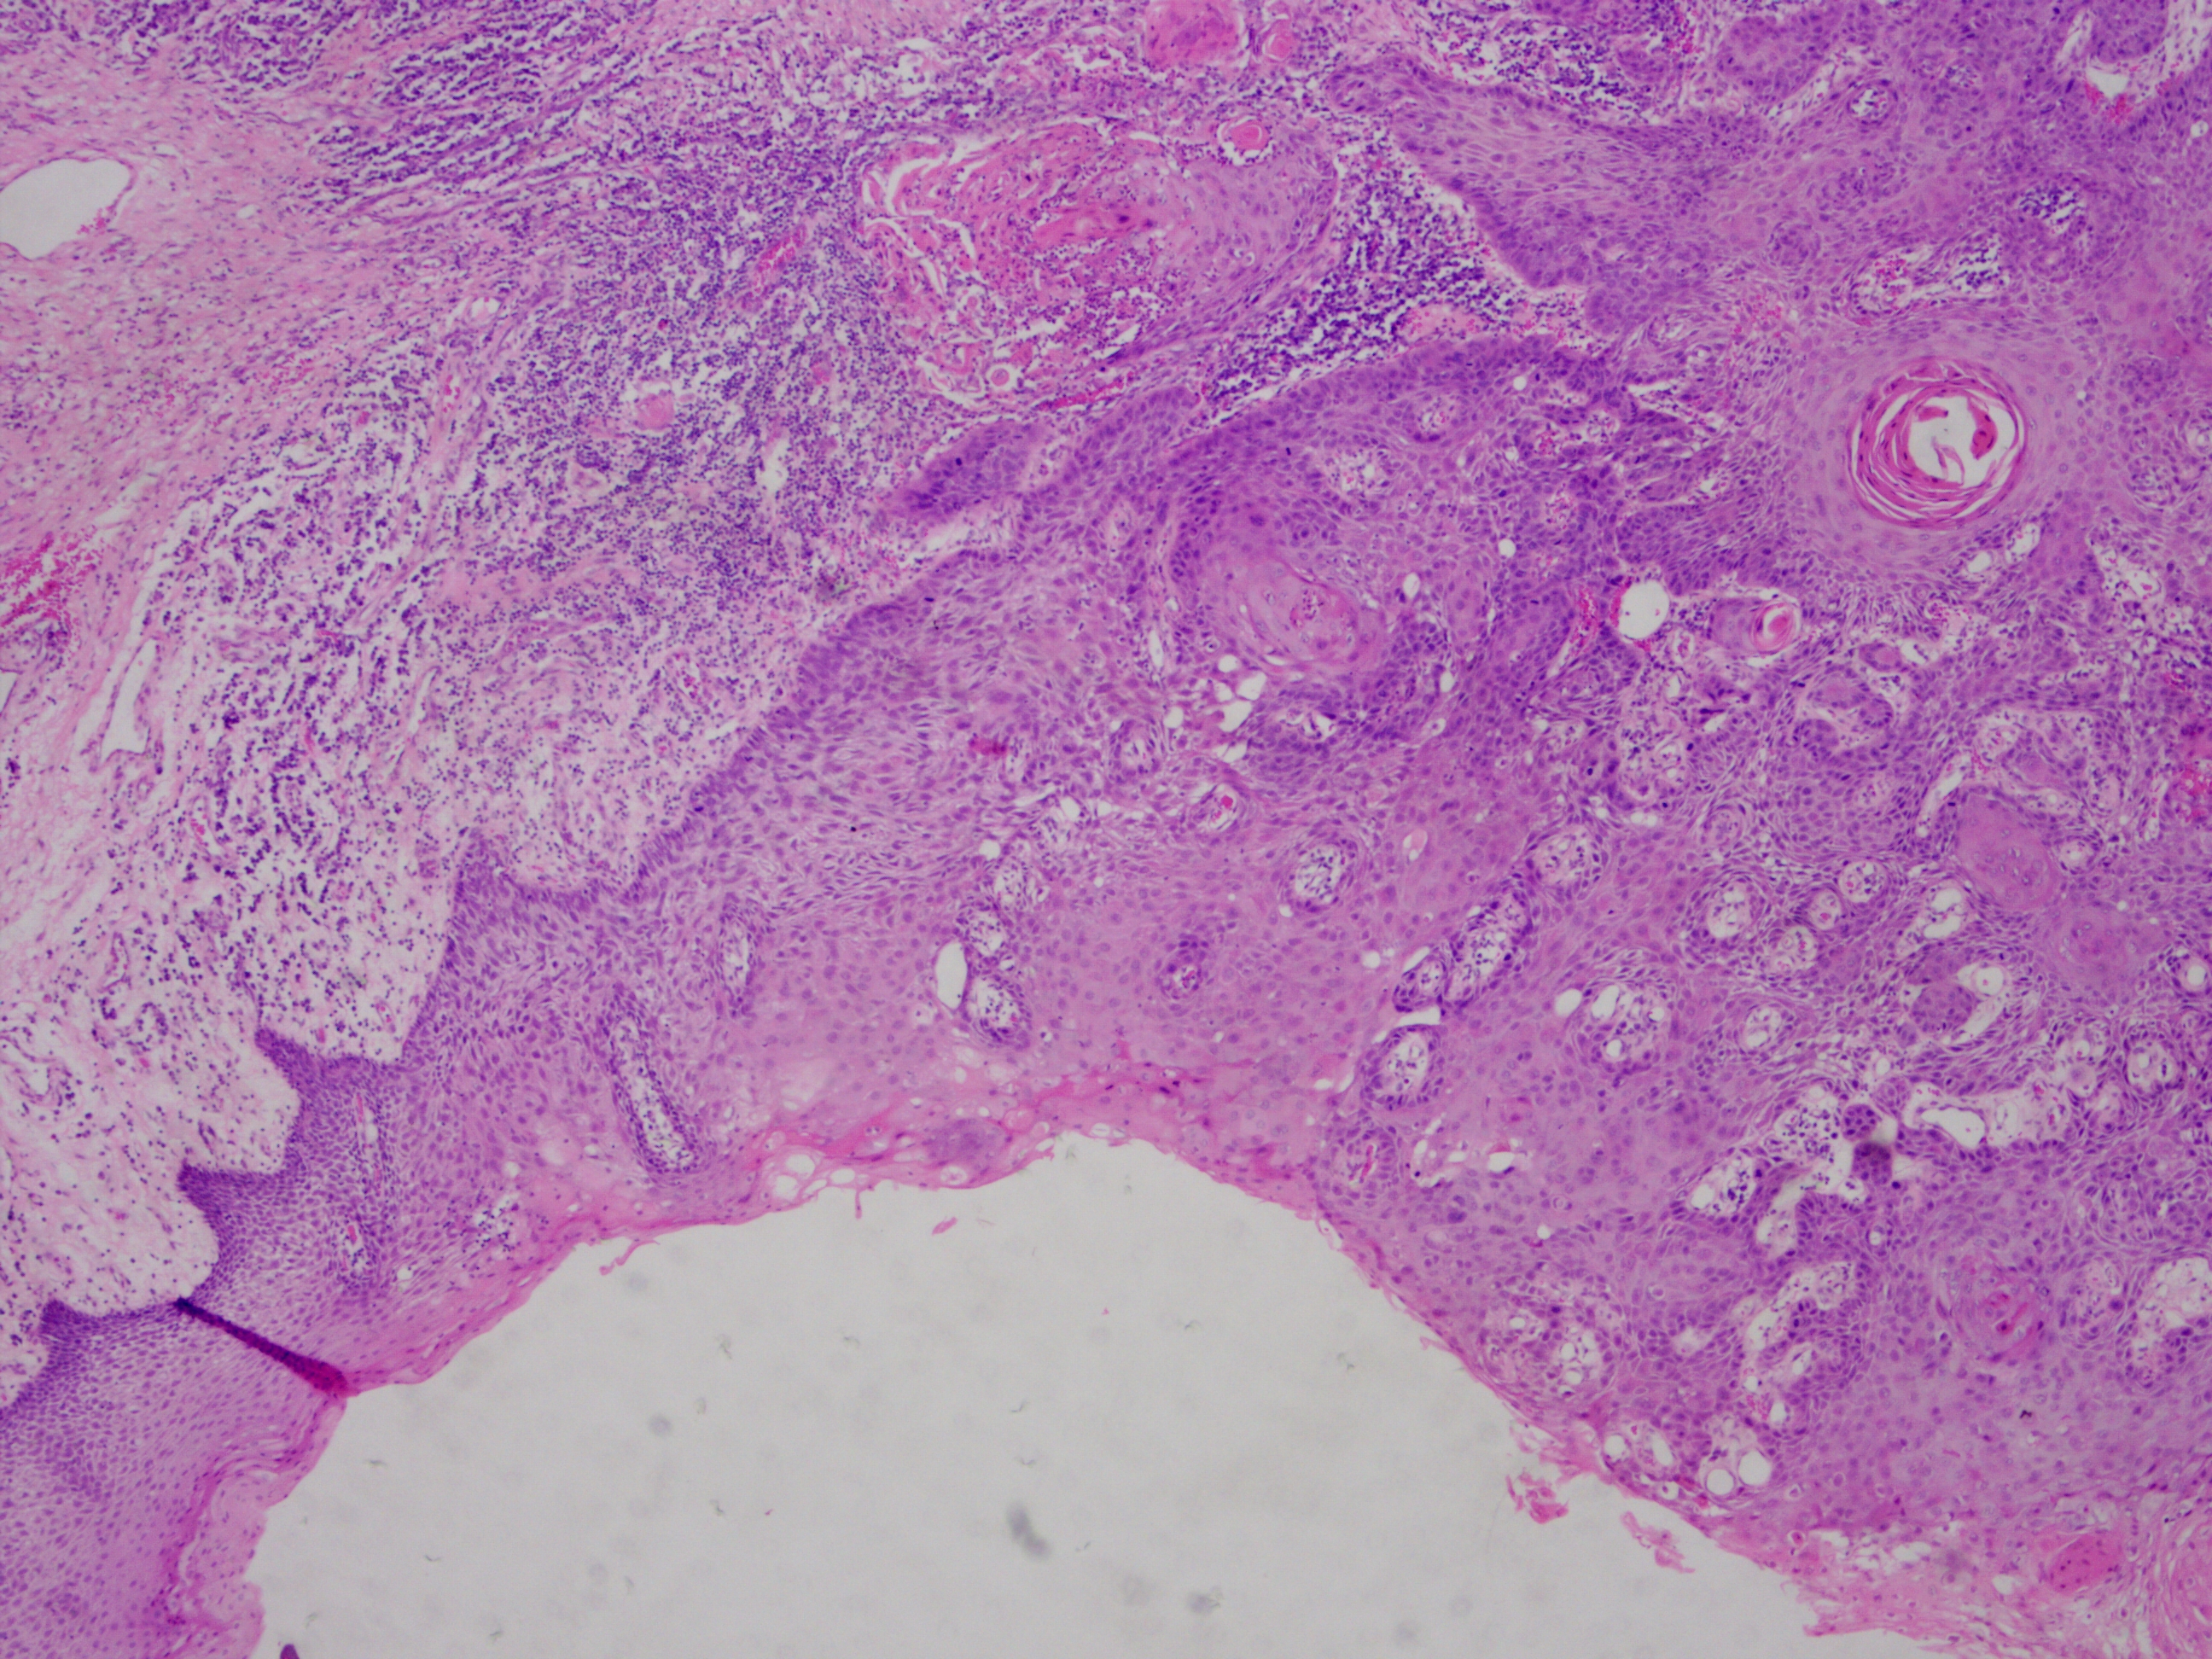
View 1: total magnification 40×.
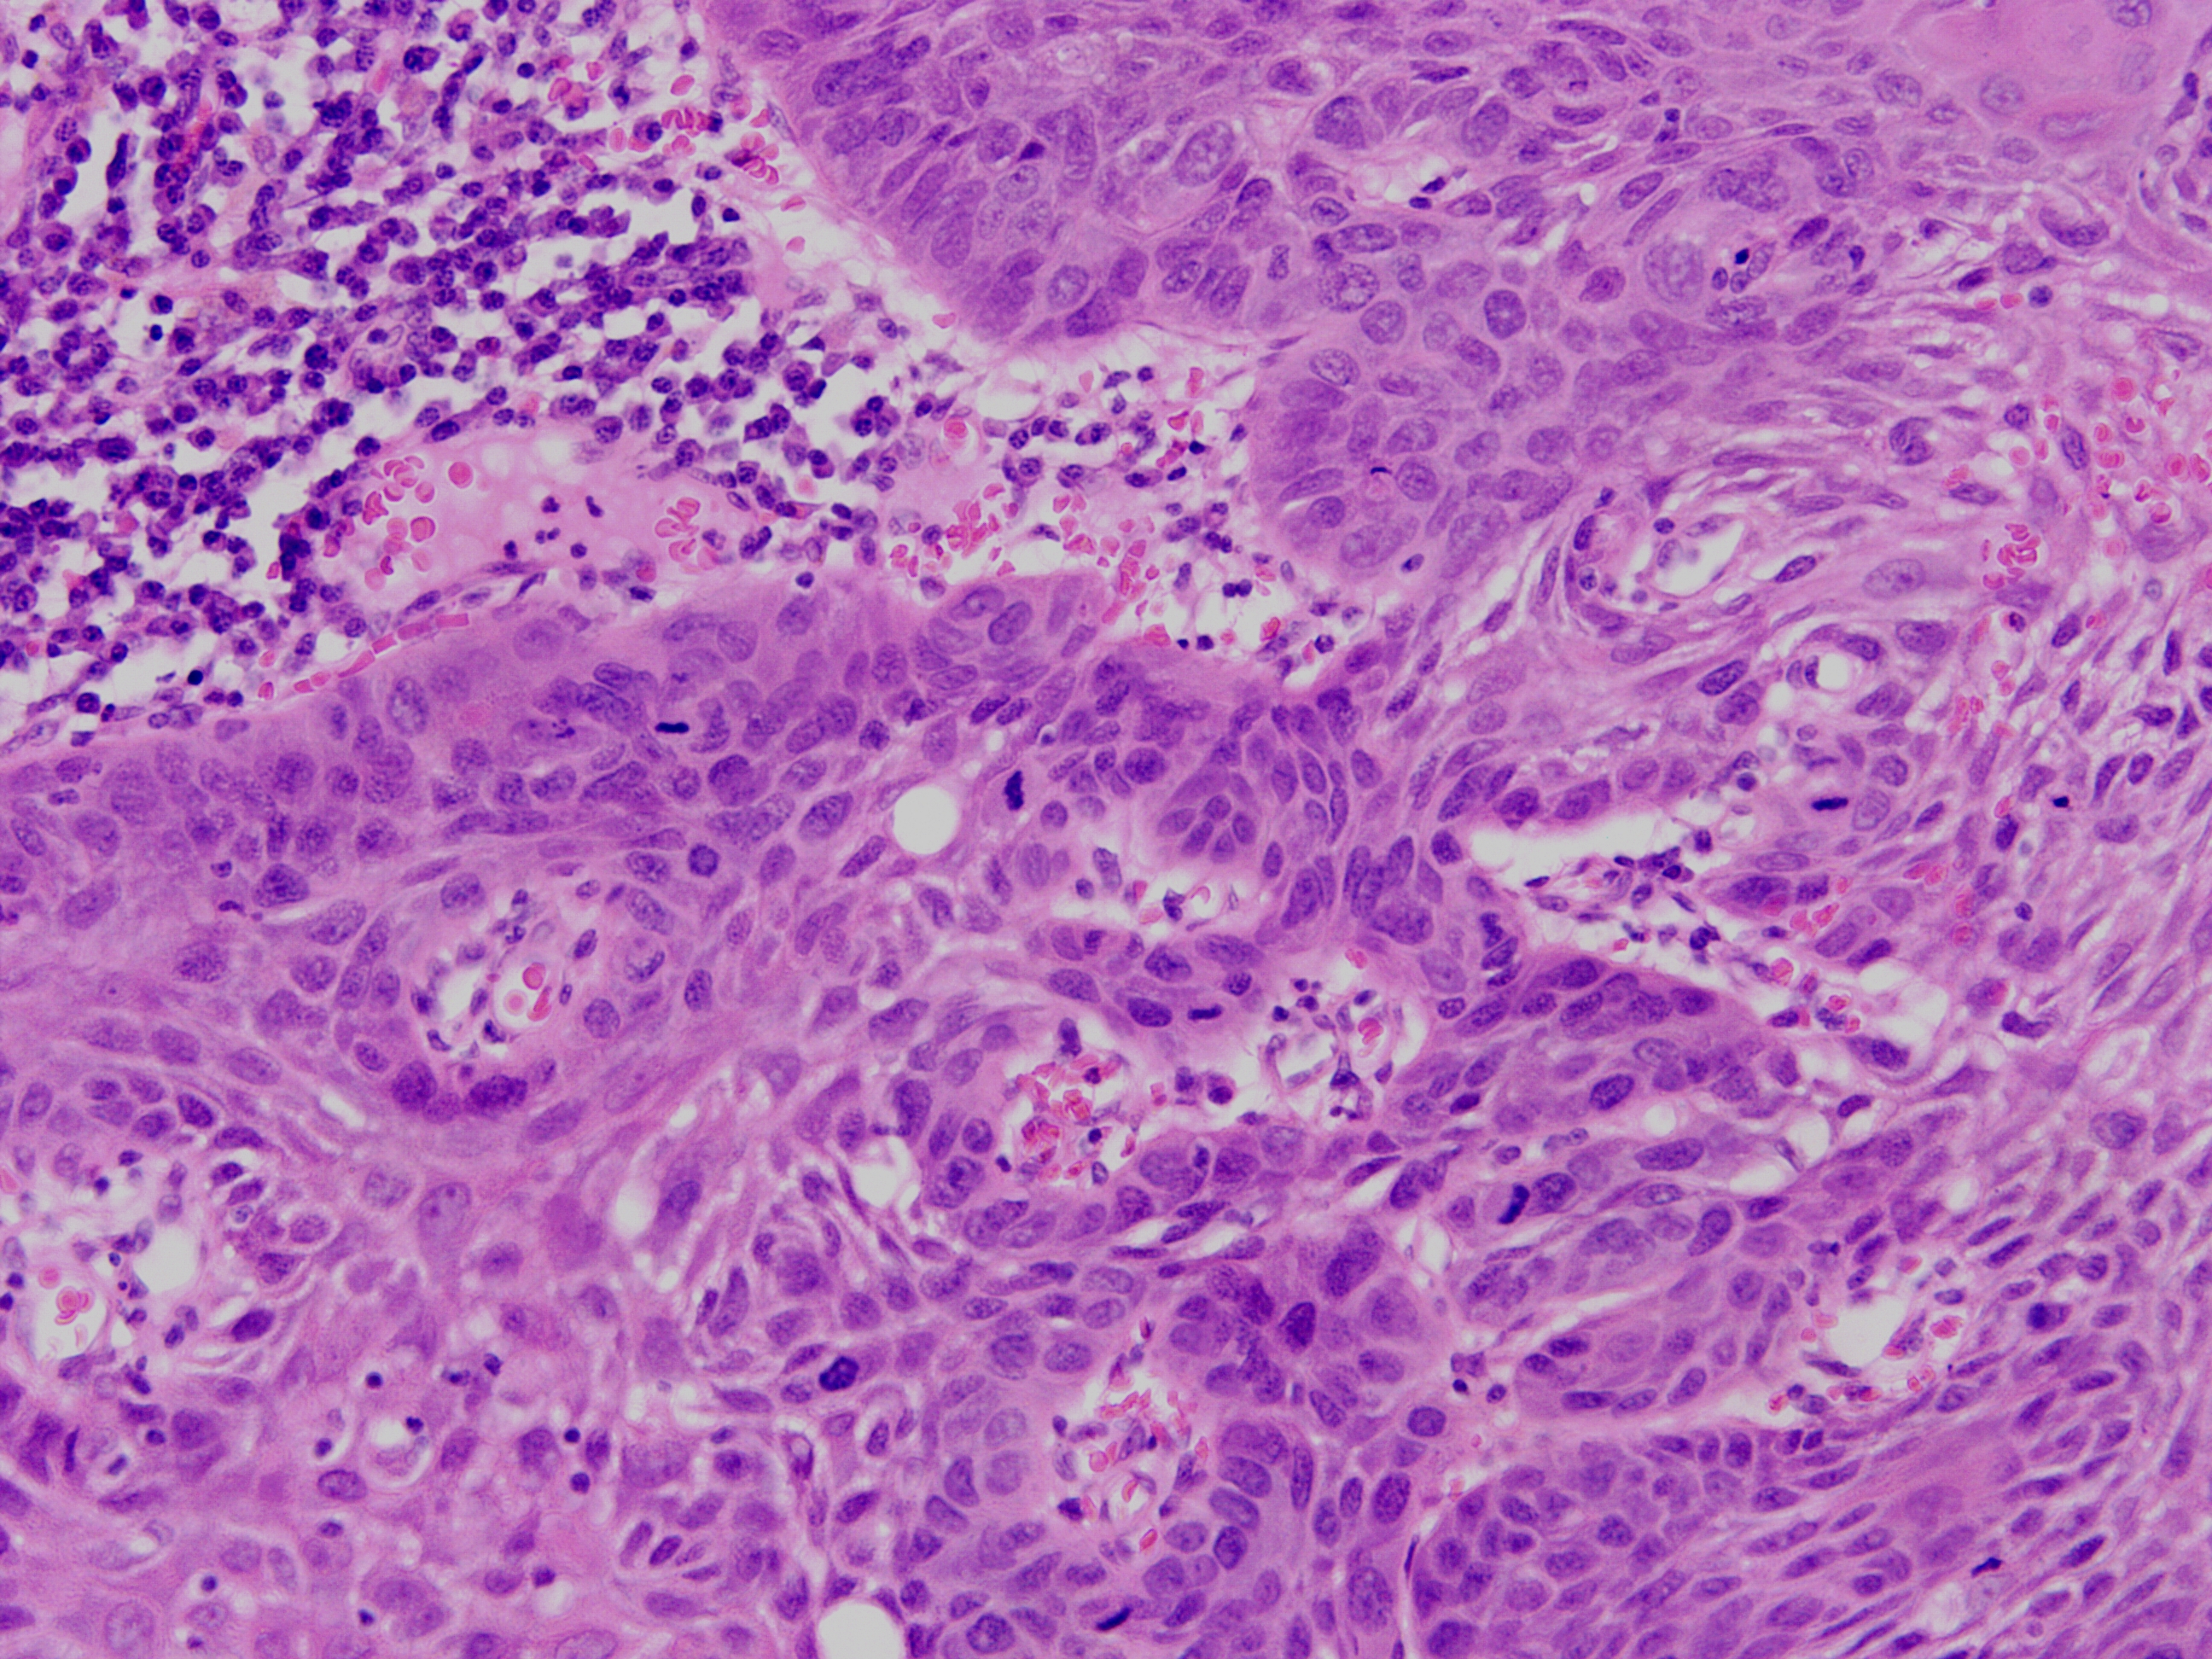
View 2: total magnification 200×.
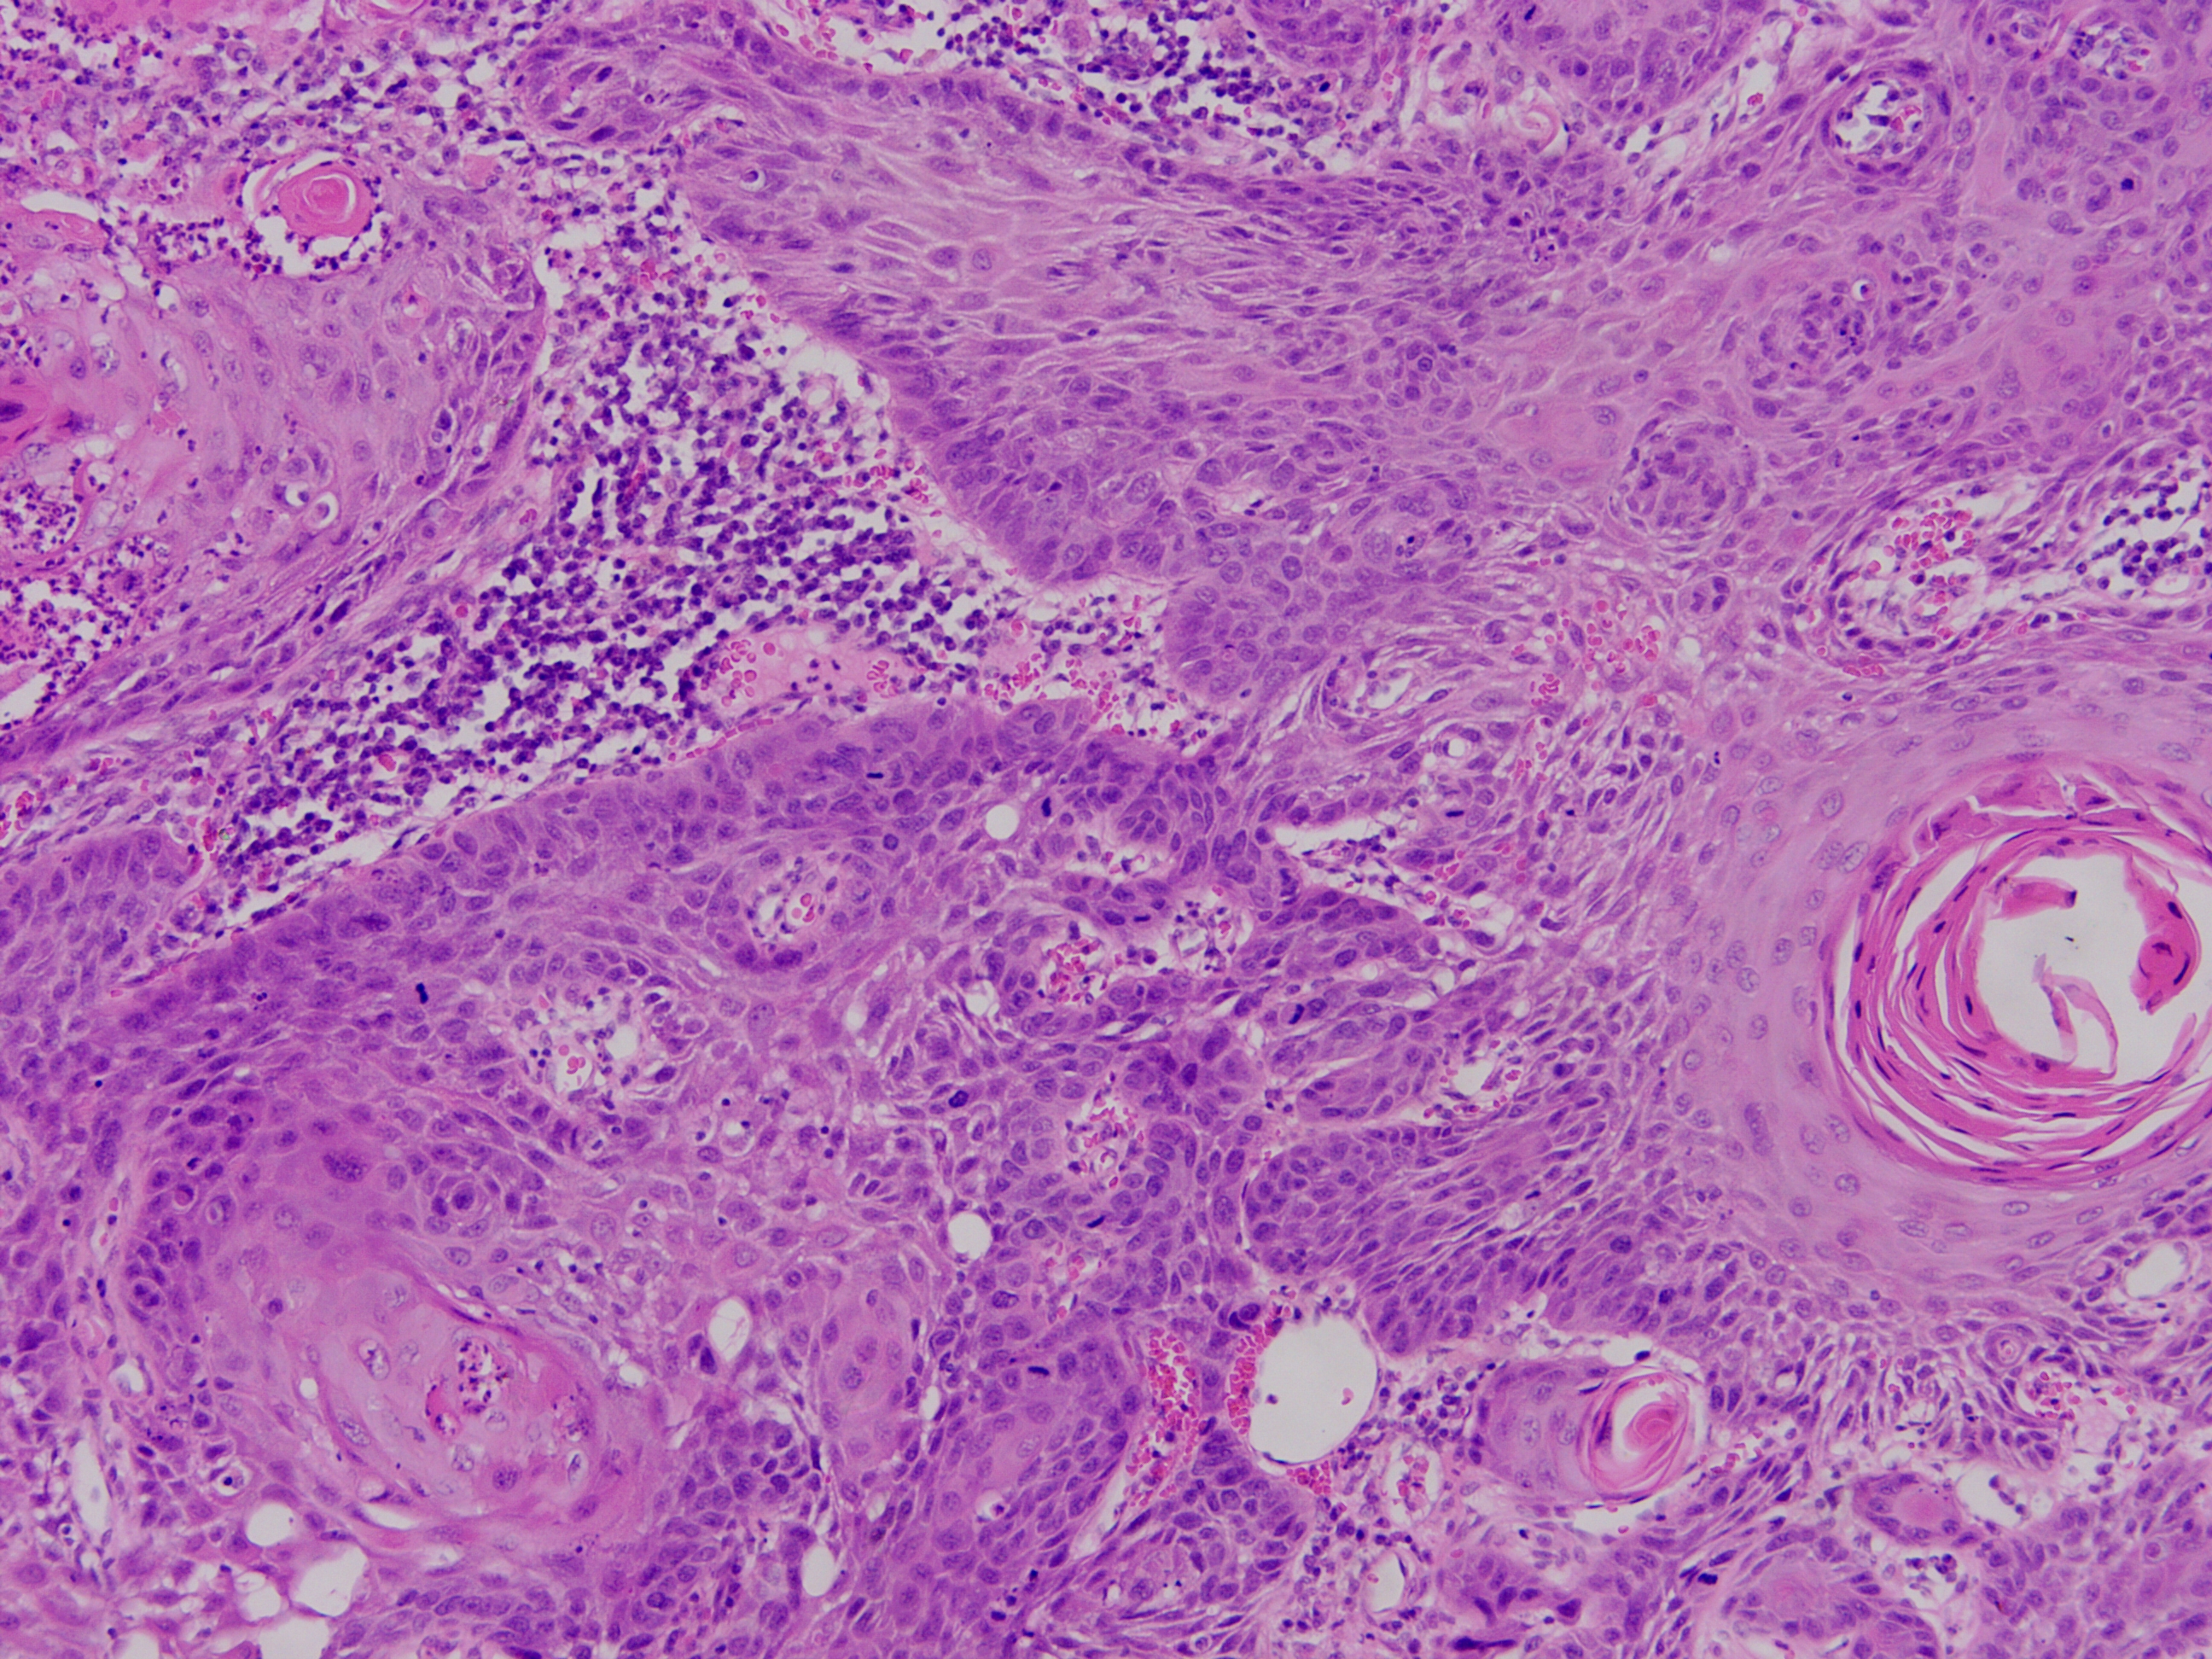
View 3: total magnification 100×.
Histology of a lesion of the tongue (H&E). The pathologist photographed the tumor.
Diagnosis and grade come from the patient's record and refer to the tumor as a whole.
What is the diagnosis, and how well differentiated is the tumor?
Squamous cell carcinoma, moderately differentiated.